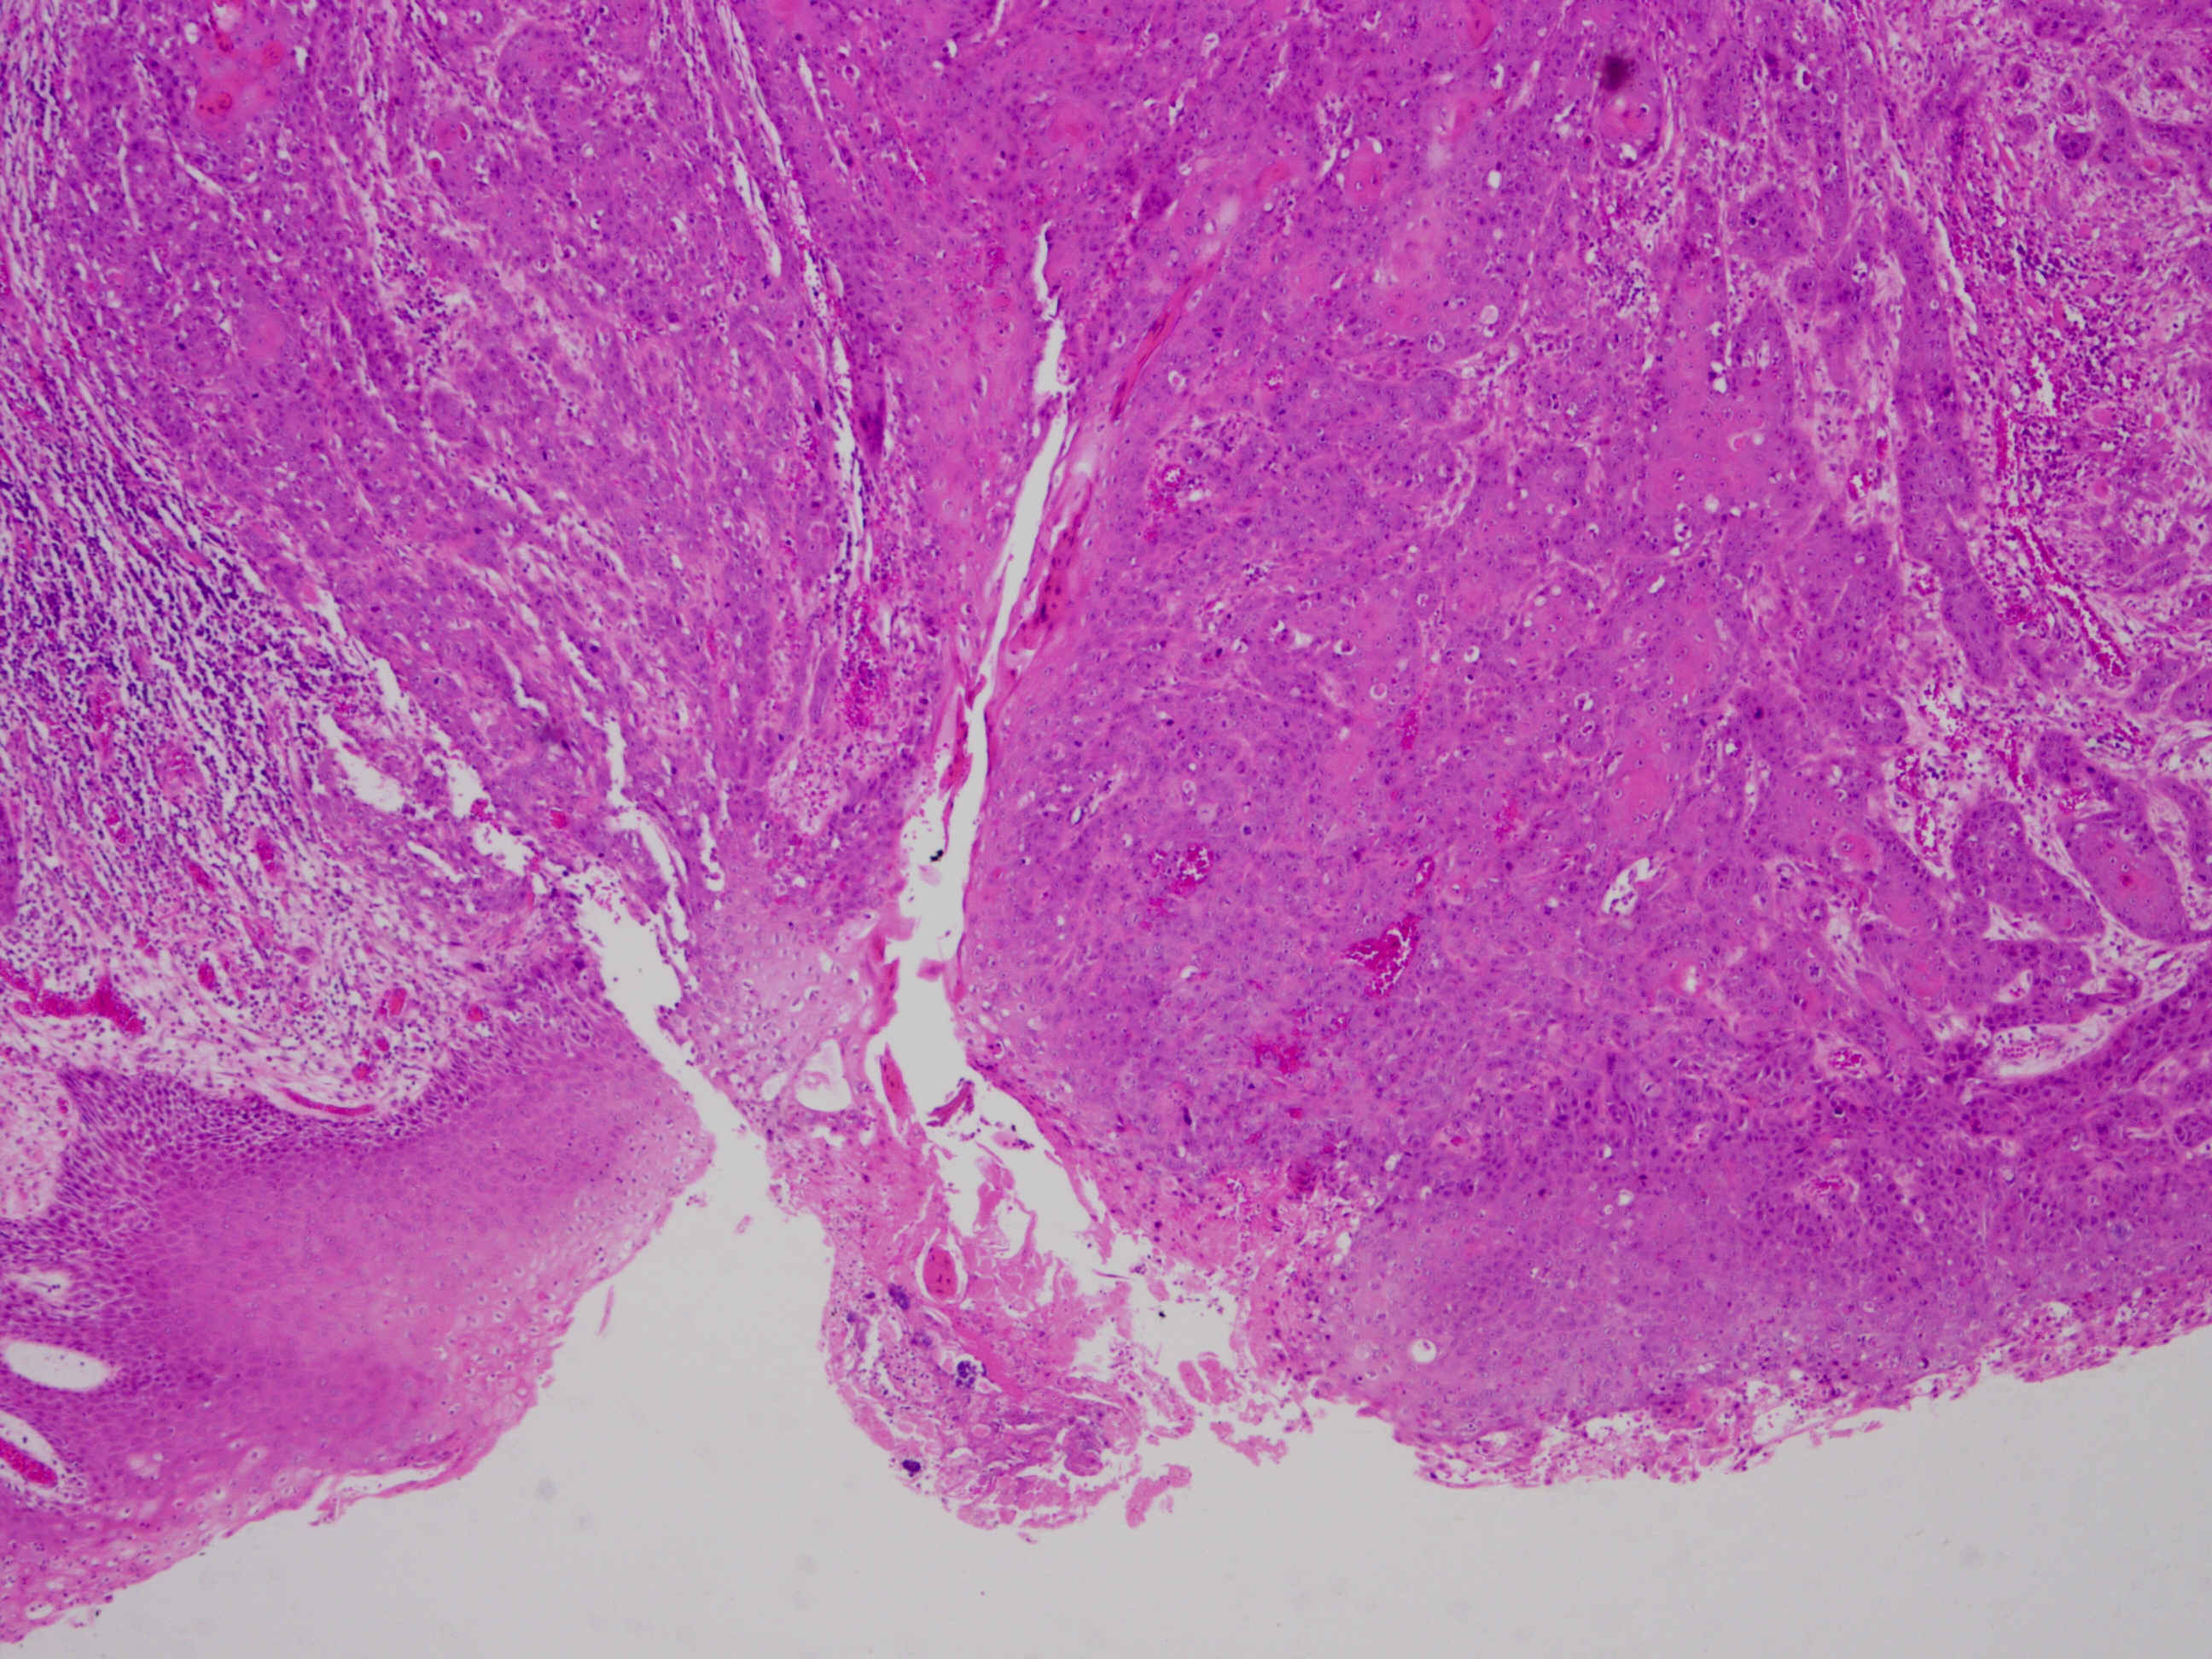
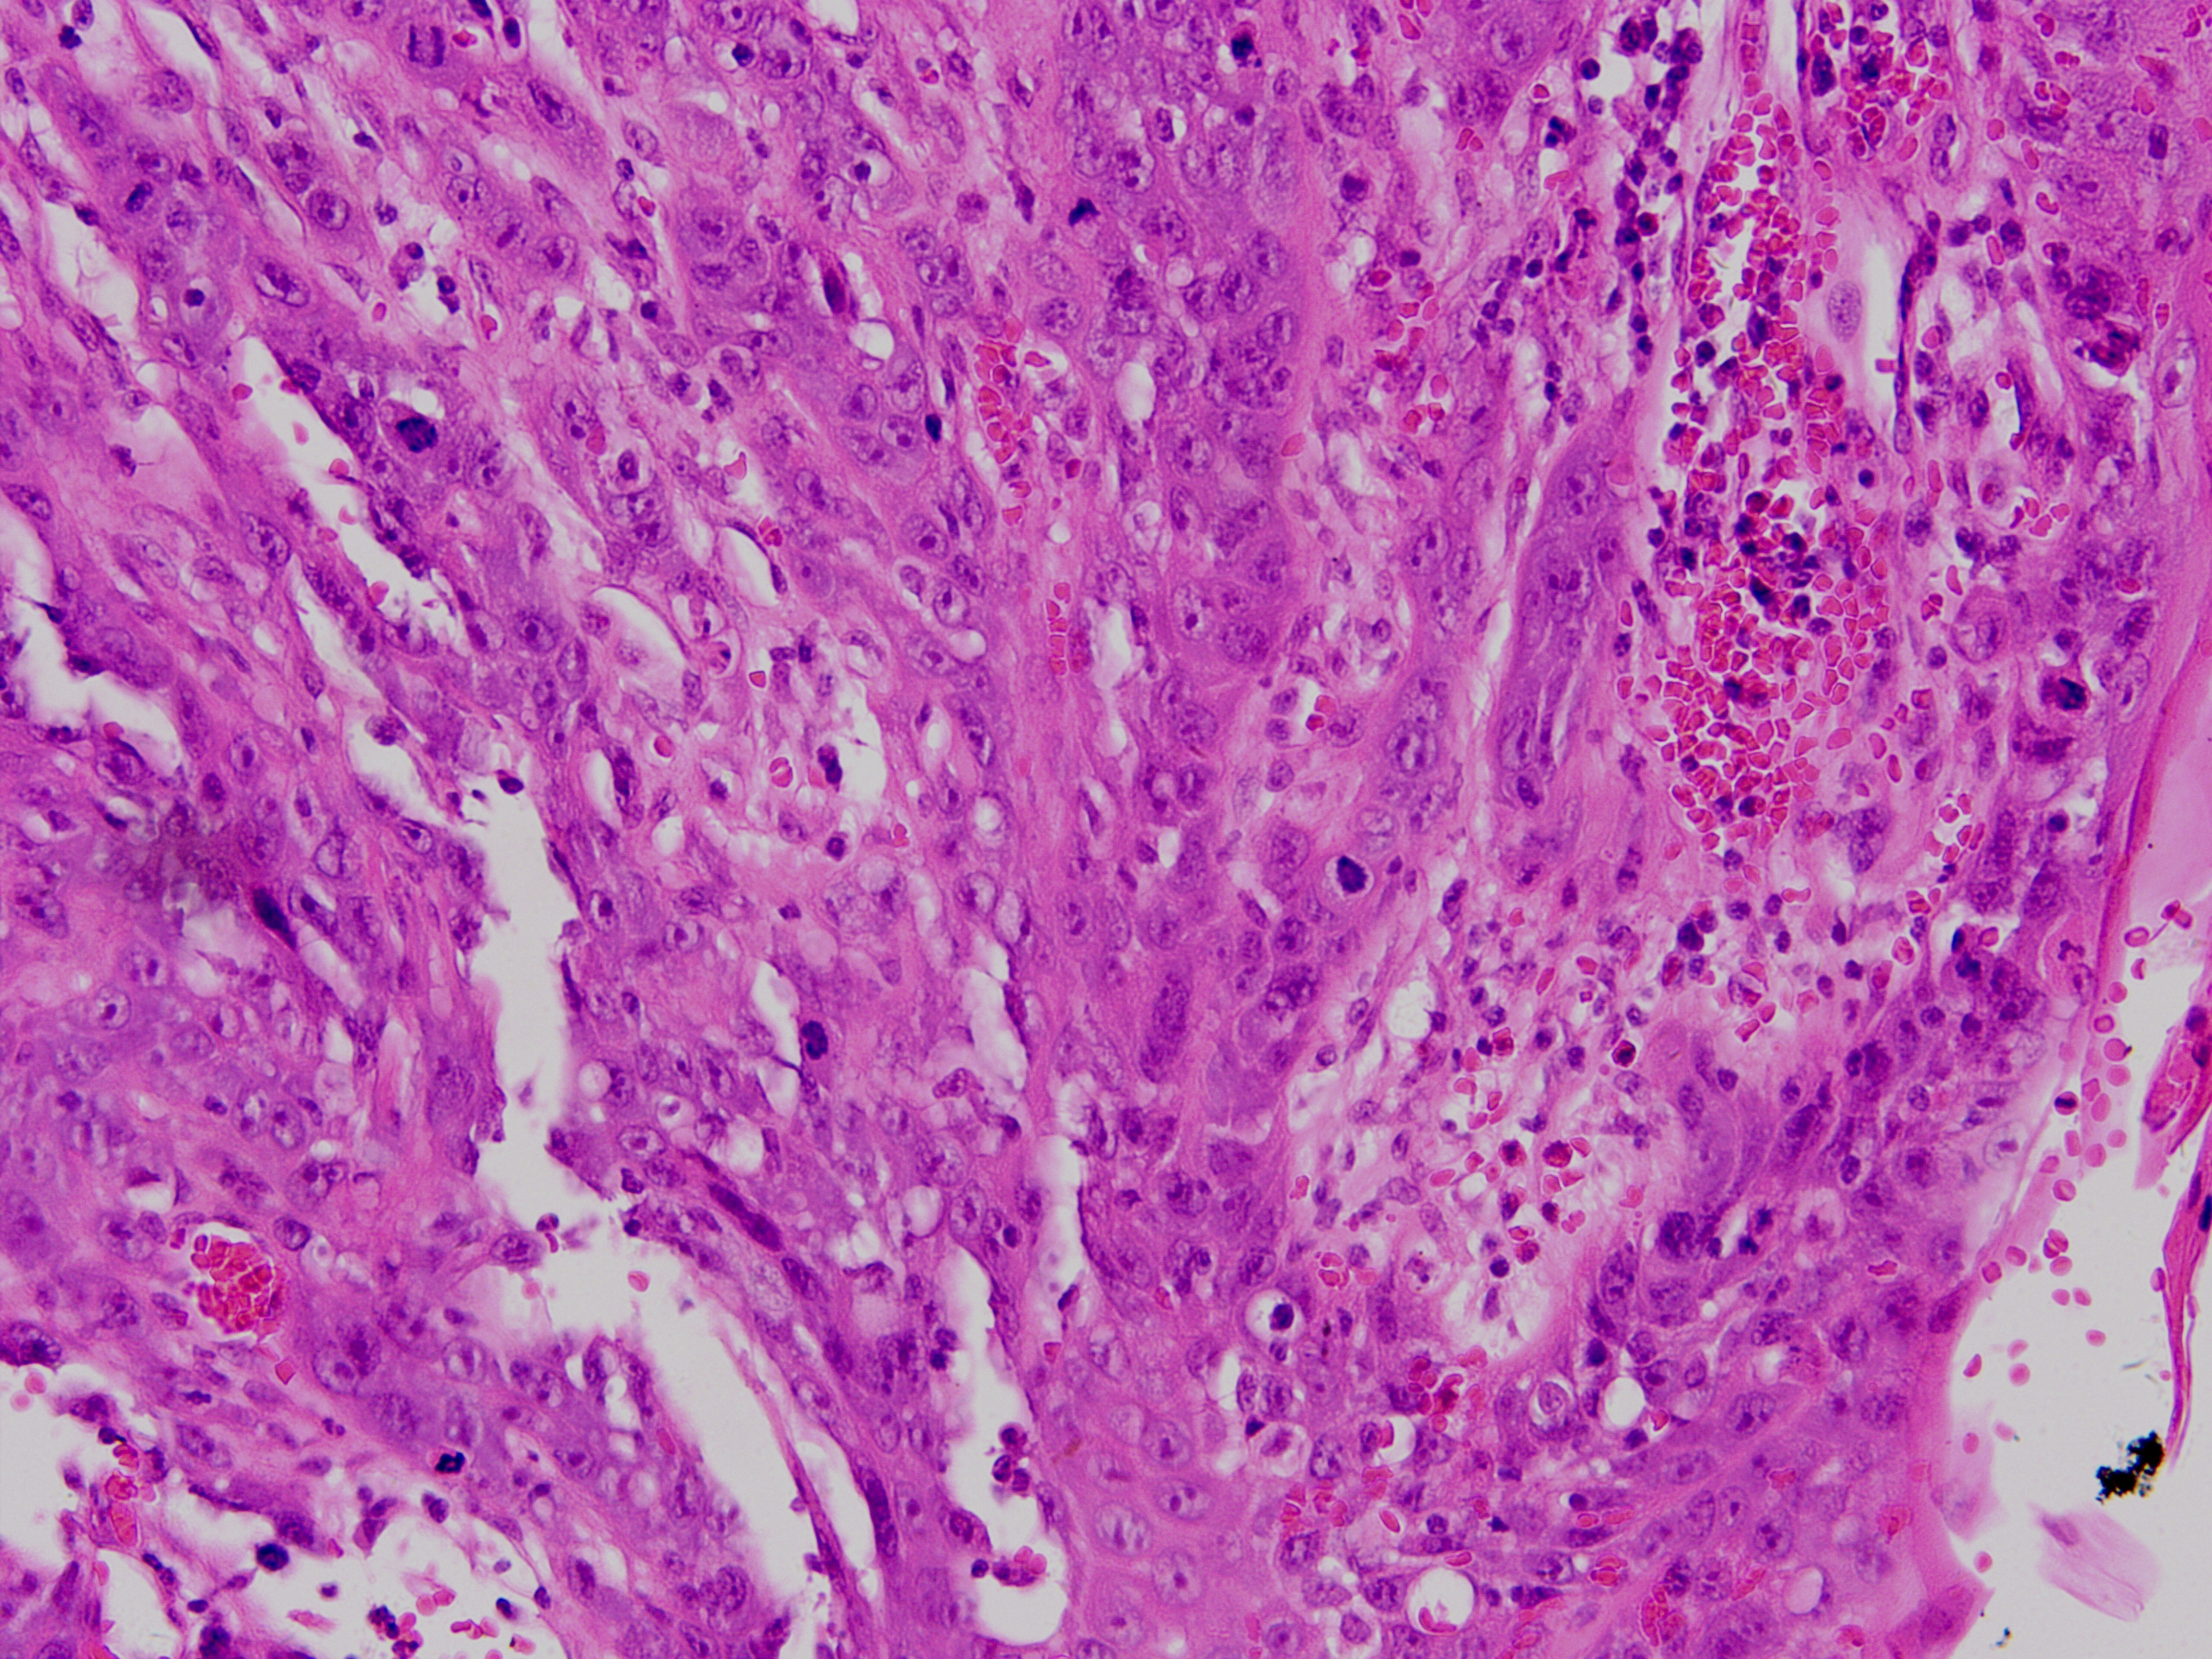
Formalin-fixed, paraffin-embedded tissue from the inner cheek, stained with H&E; two microscope photos from the tumor.
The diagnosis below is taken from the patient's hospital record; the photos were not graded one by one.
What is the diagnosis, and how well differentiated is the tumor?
Moderately differentiated oral squamous cell carcinoma.